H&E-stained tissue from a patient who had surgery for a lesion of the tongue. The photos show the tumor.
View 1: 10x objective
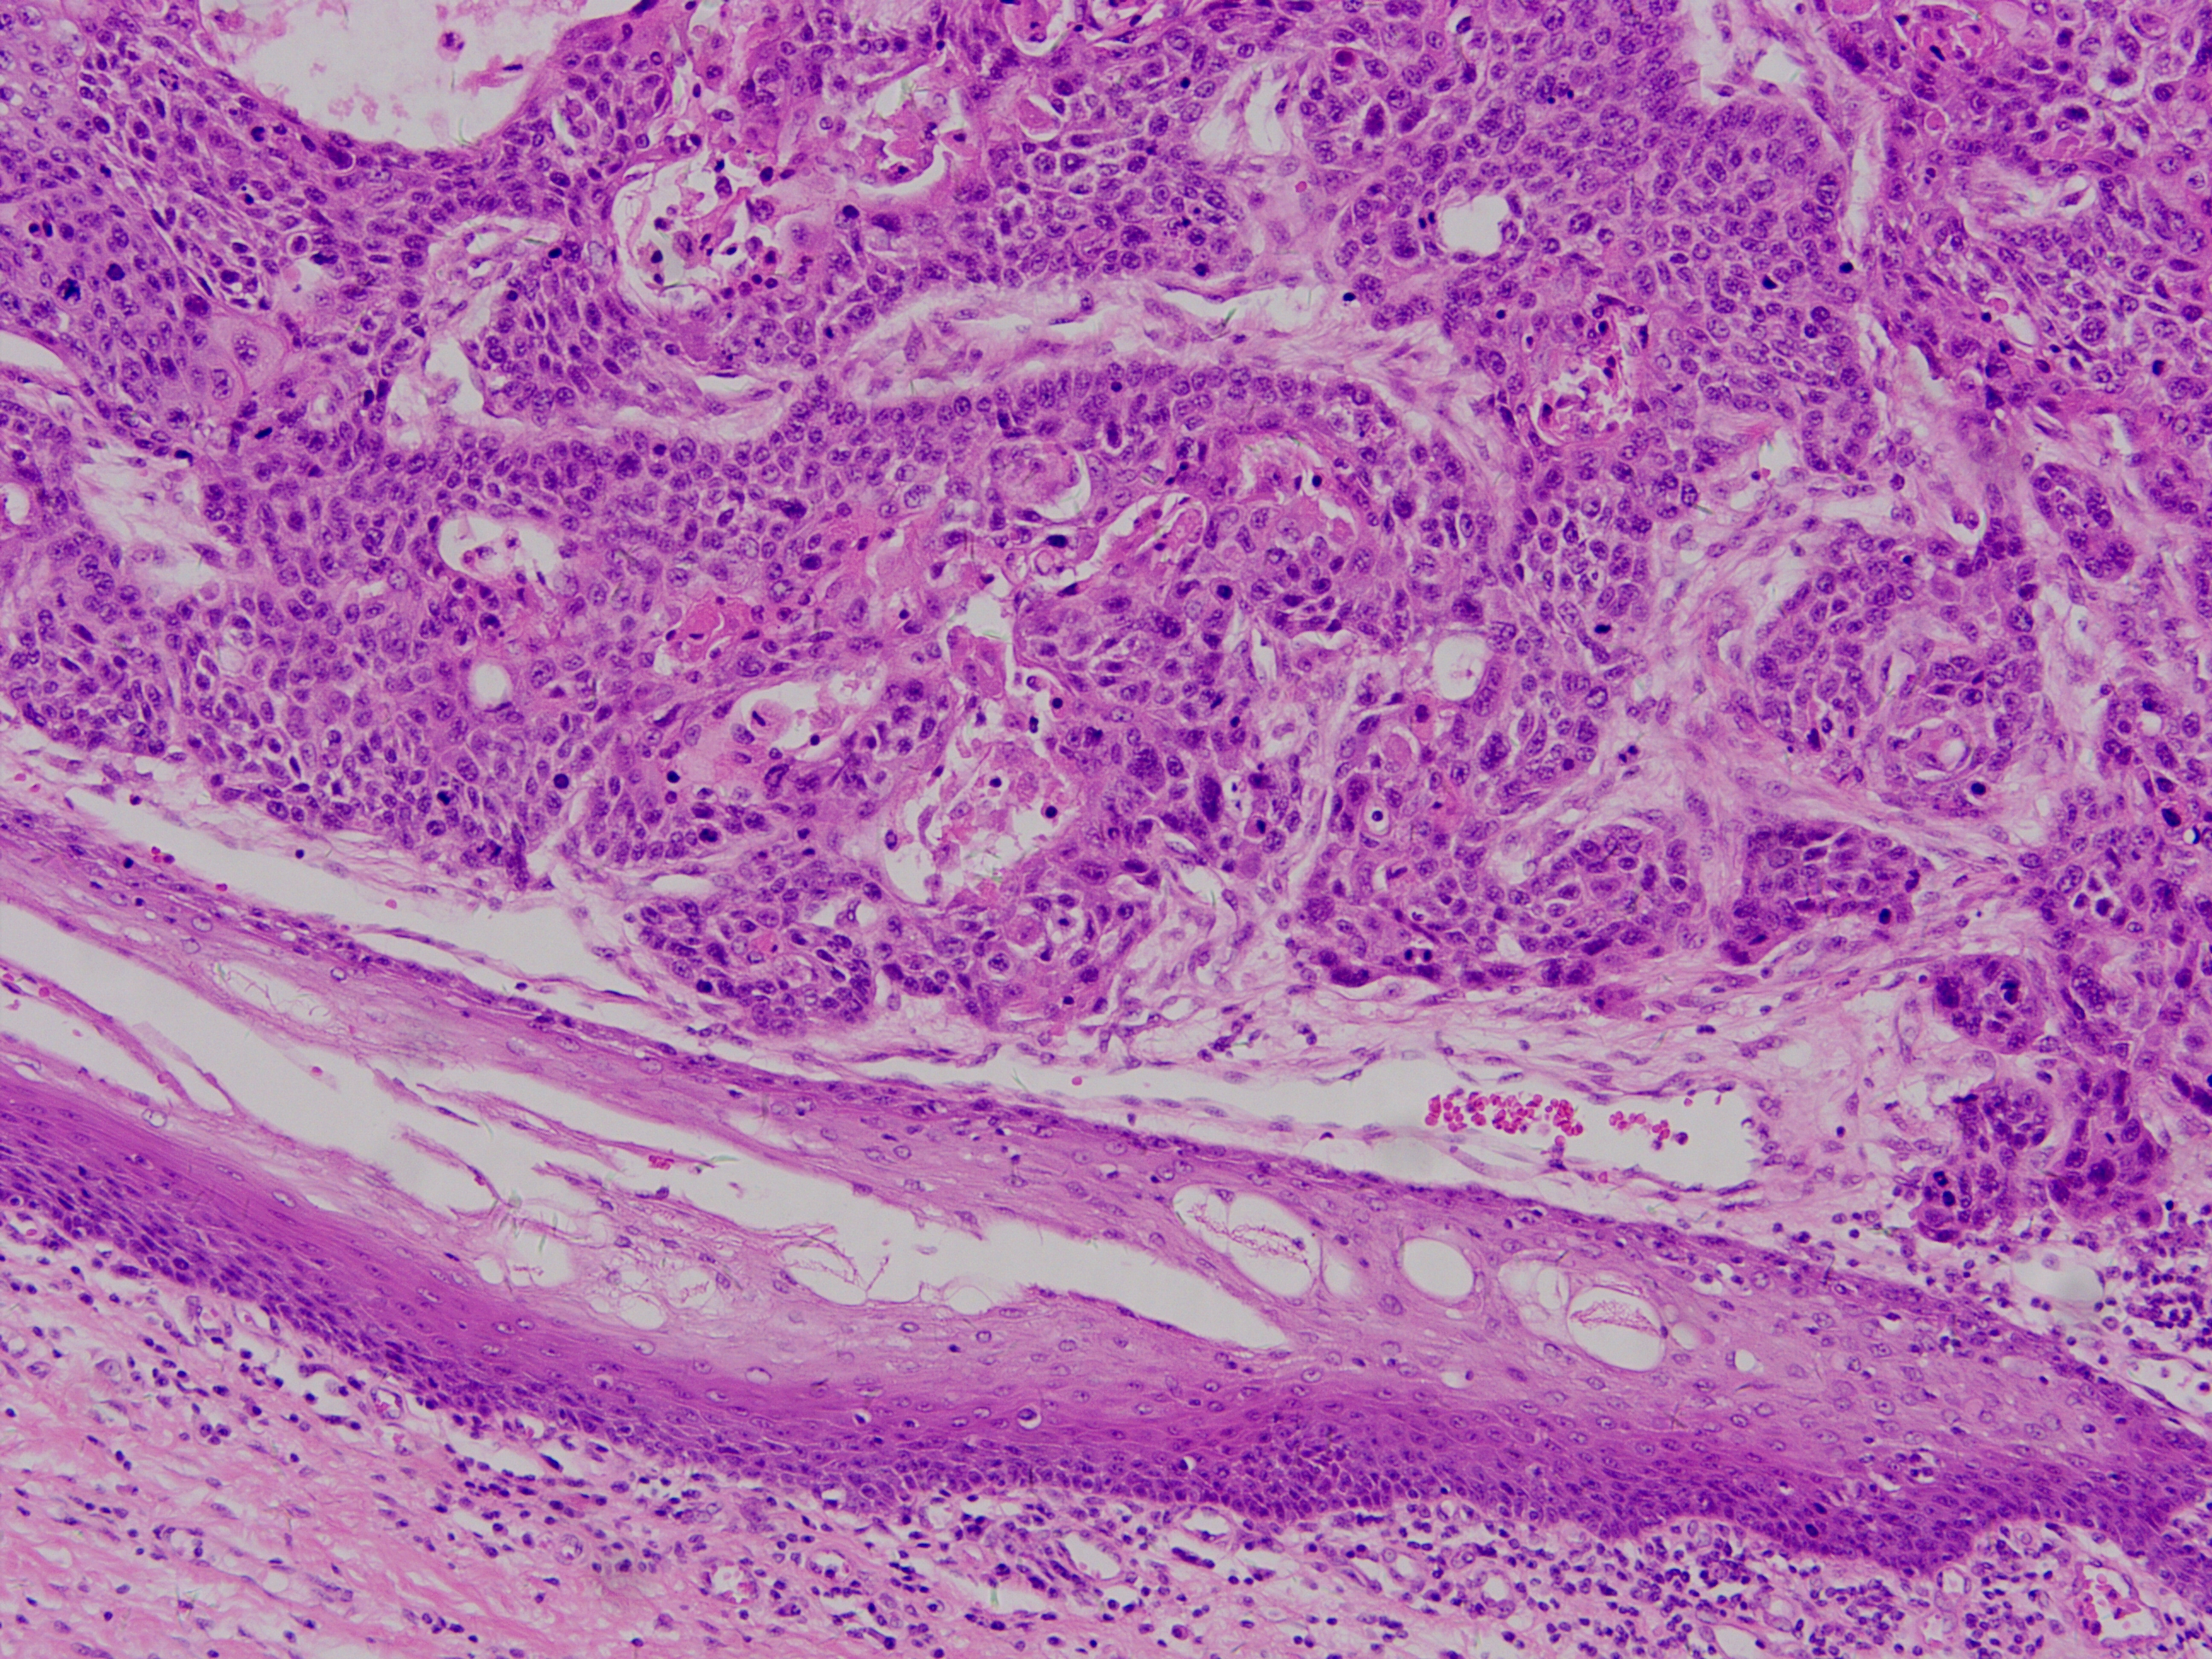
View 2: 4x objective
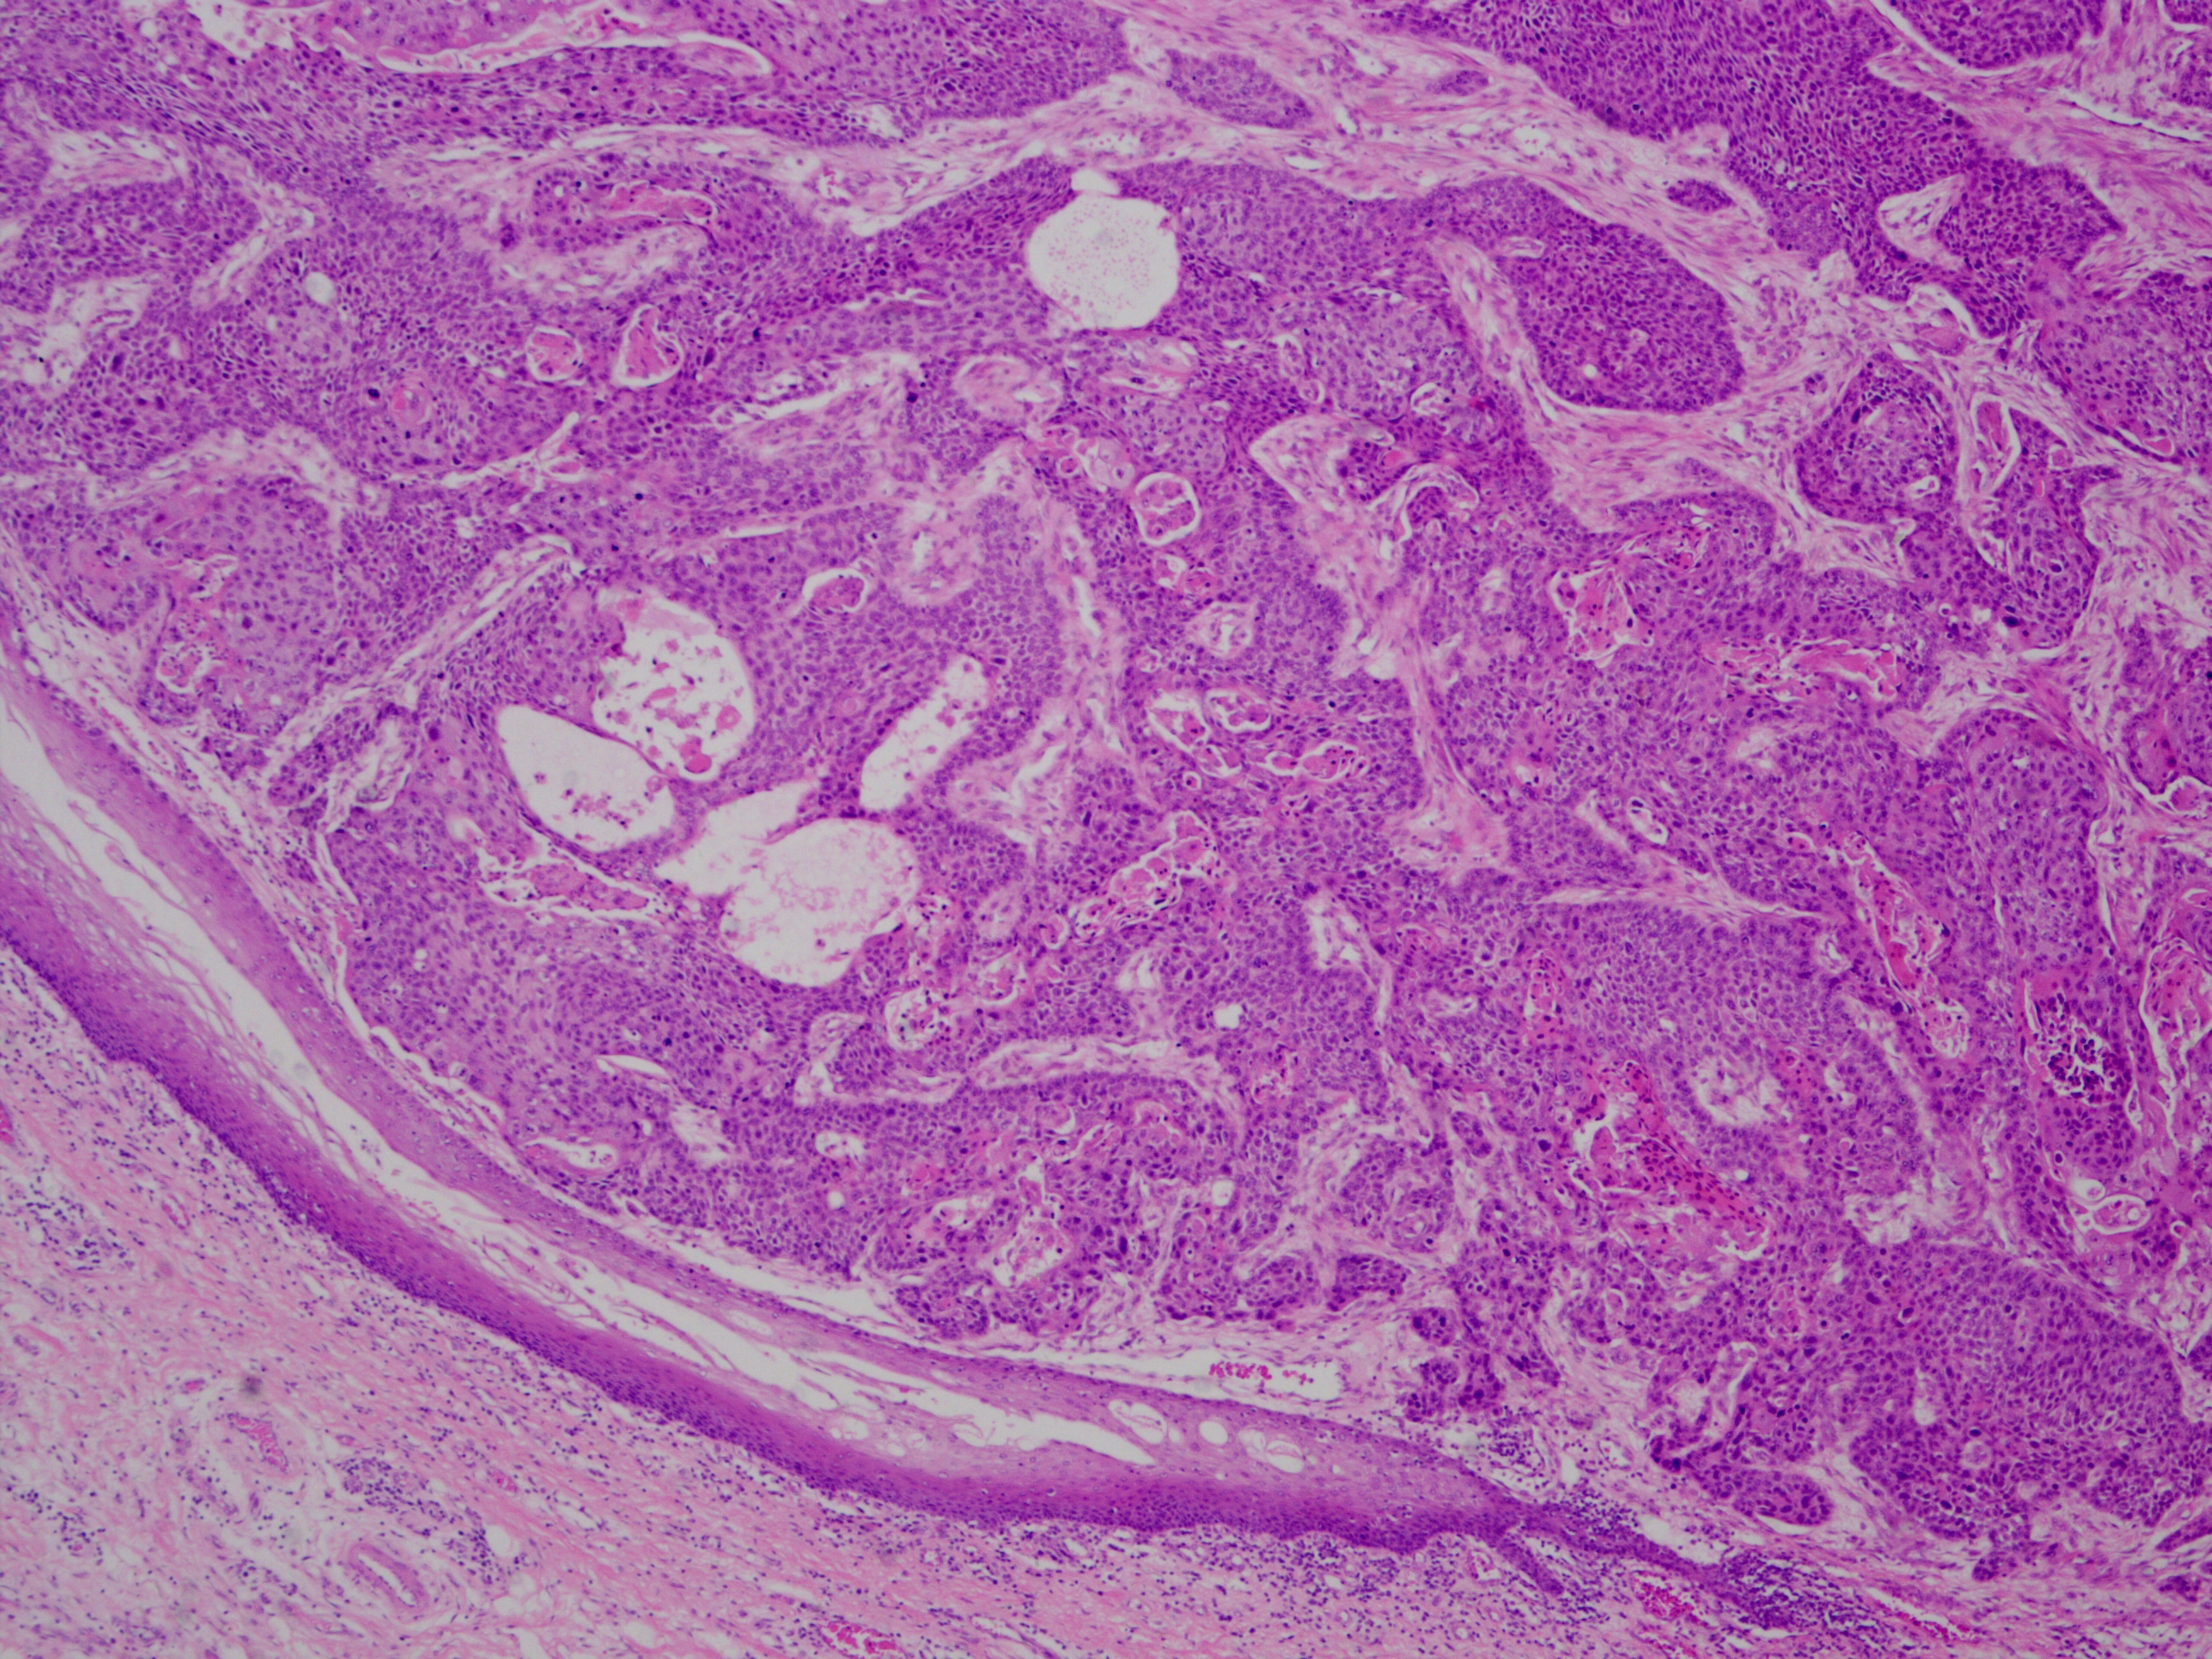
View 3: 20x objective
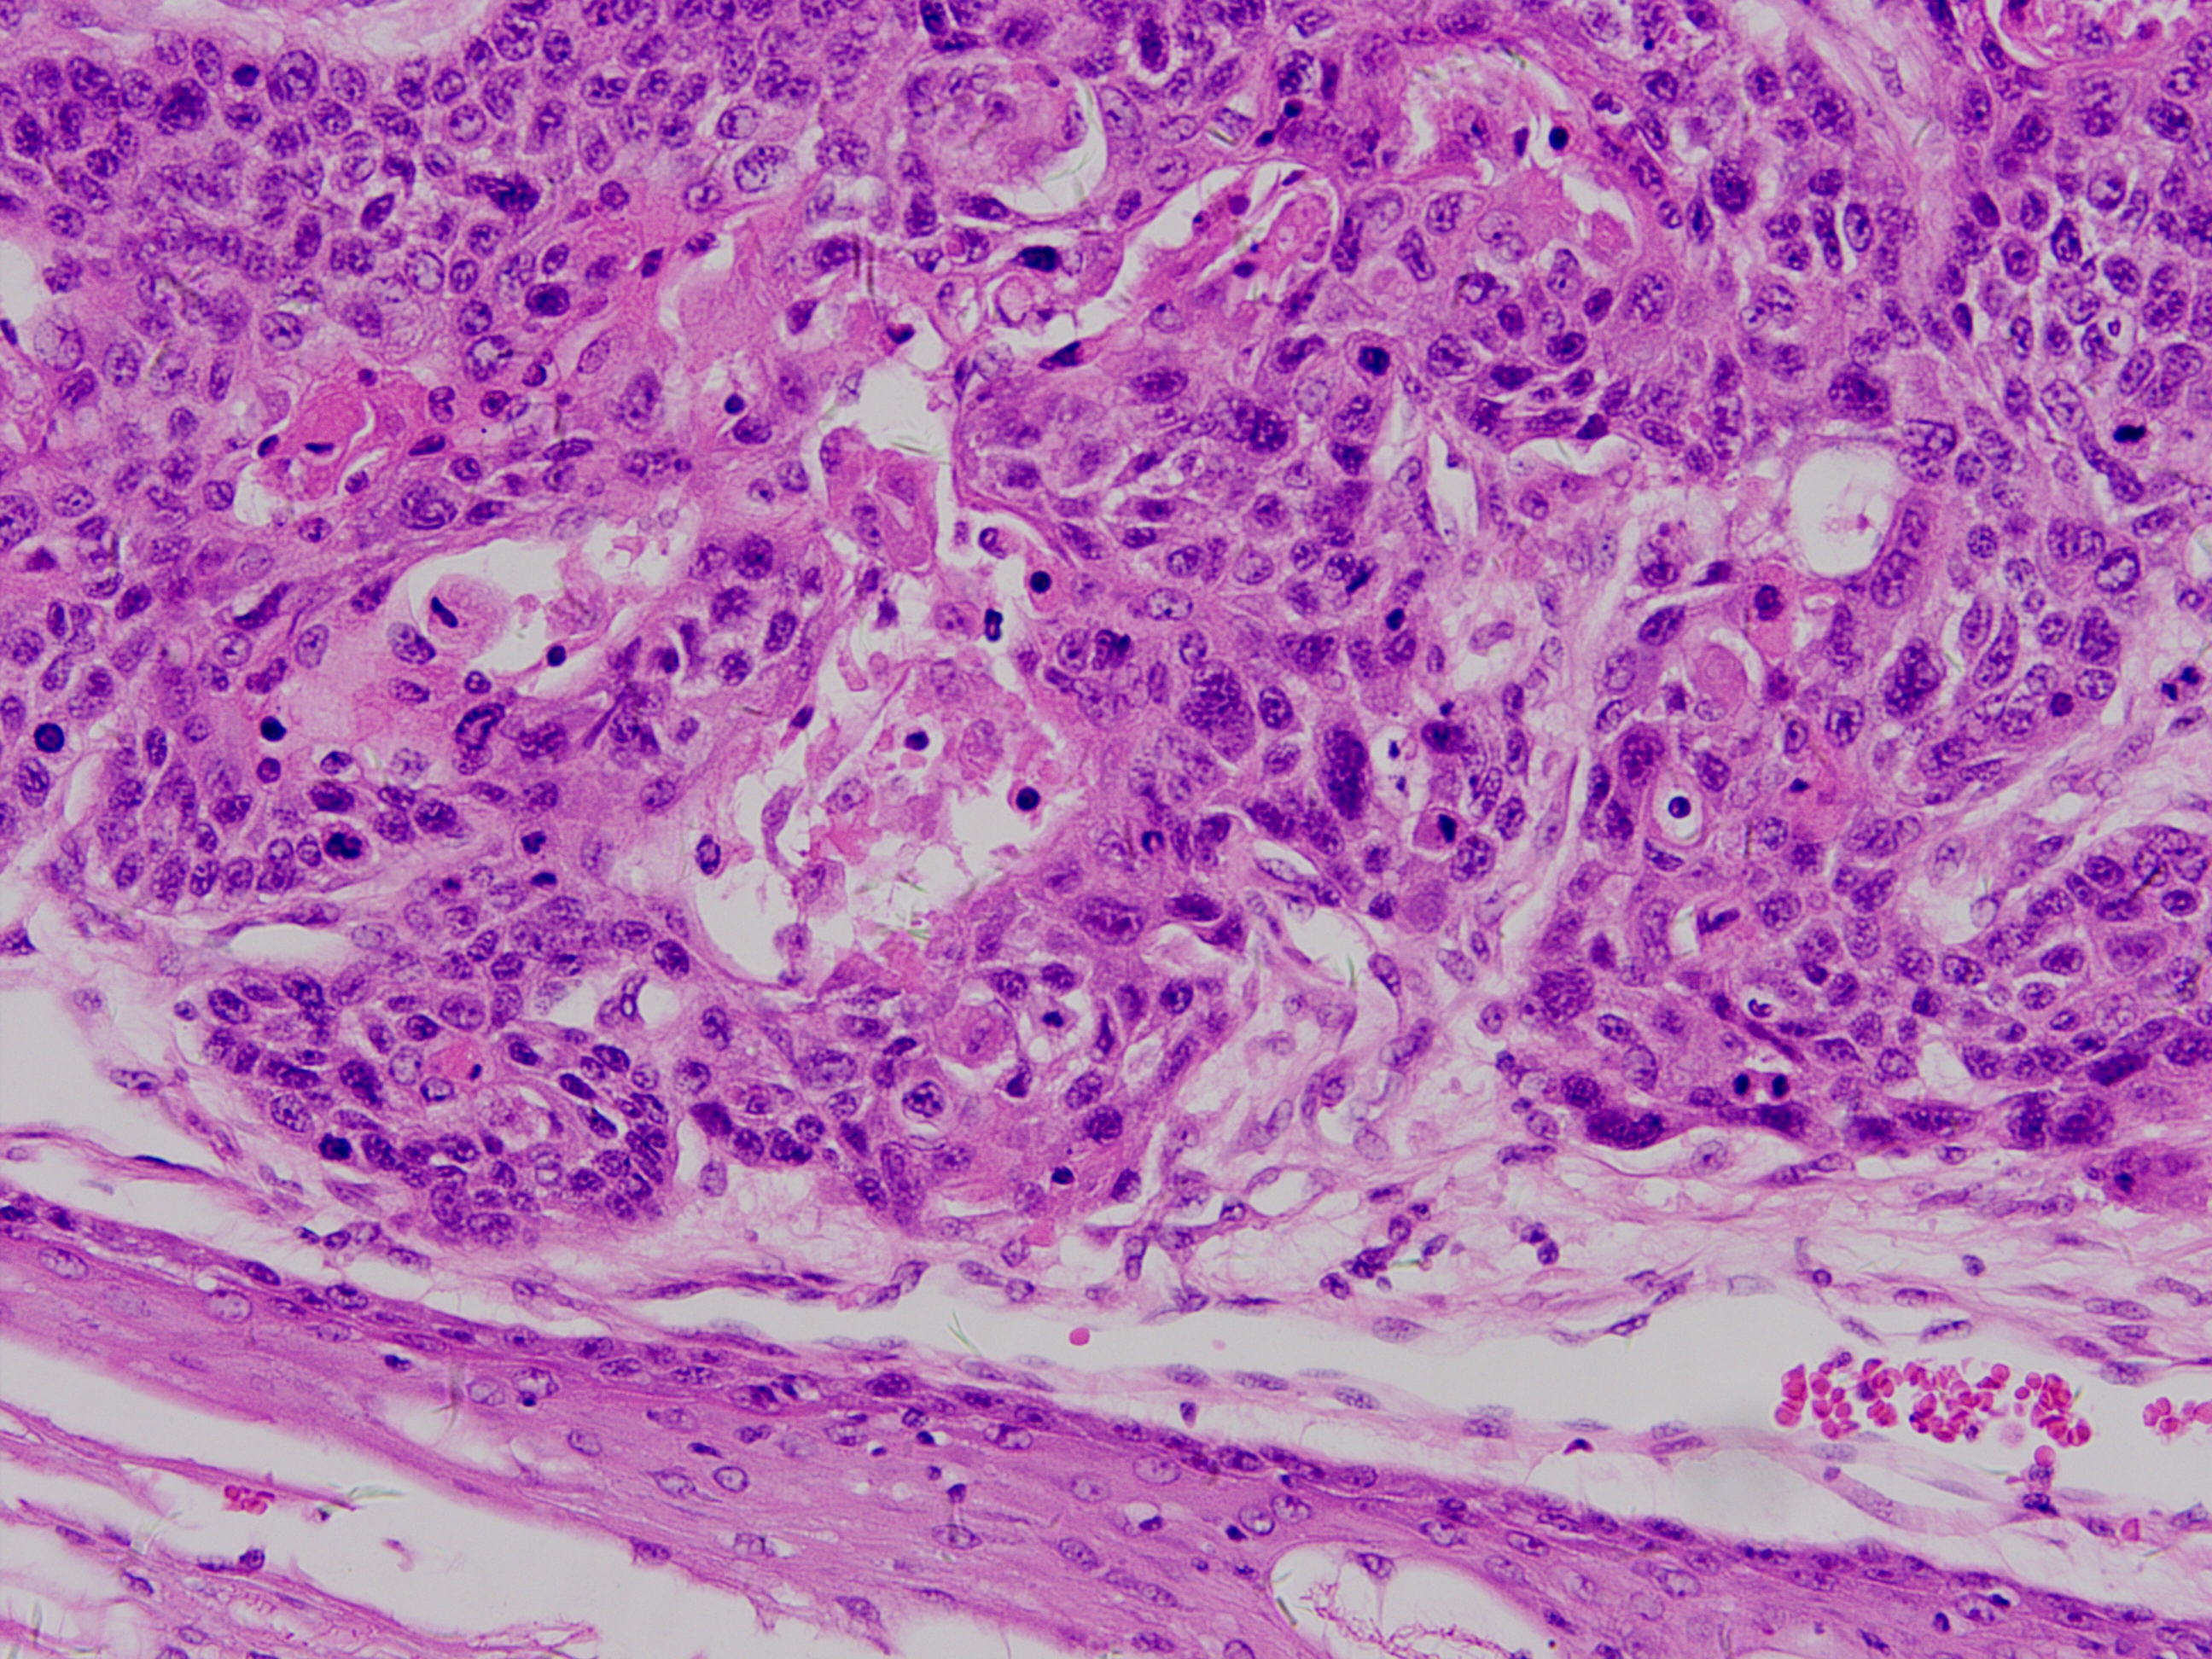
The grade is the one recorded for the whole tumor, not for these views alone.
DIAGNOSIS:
Oral squamous cell carcinoma, moderately differentiated.